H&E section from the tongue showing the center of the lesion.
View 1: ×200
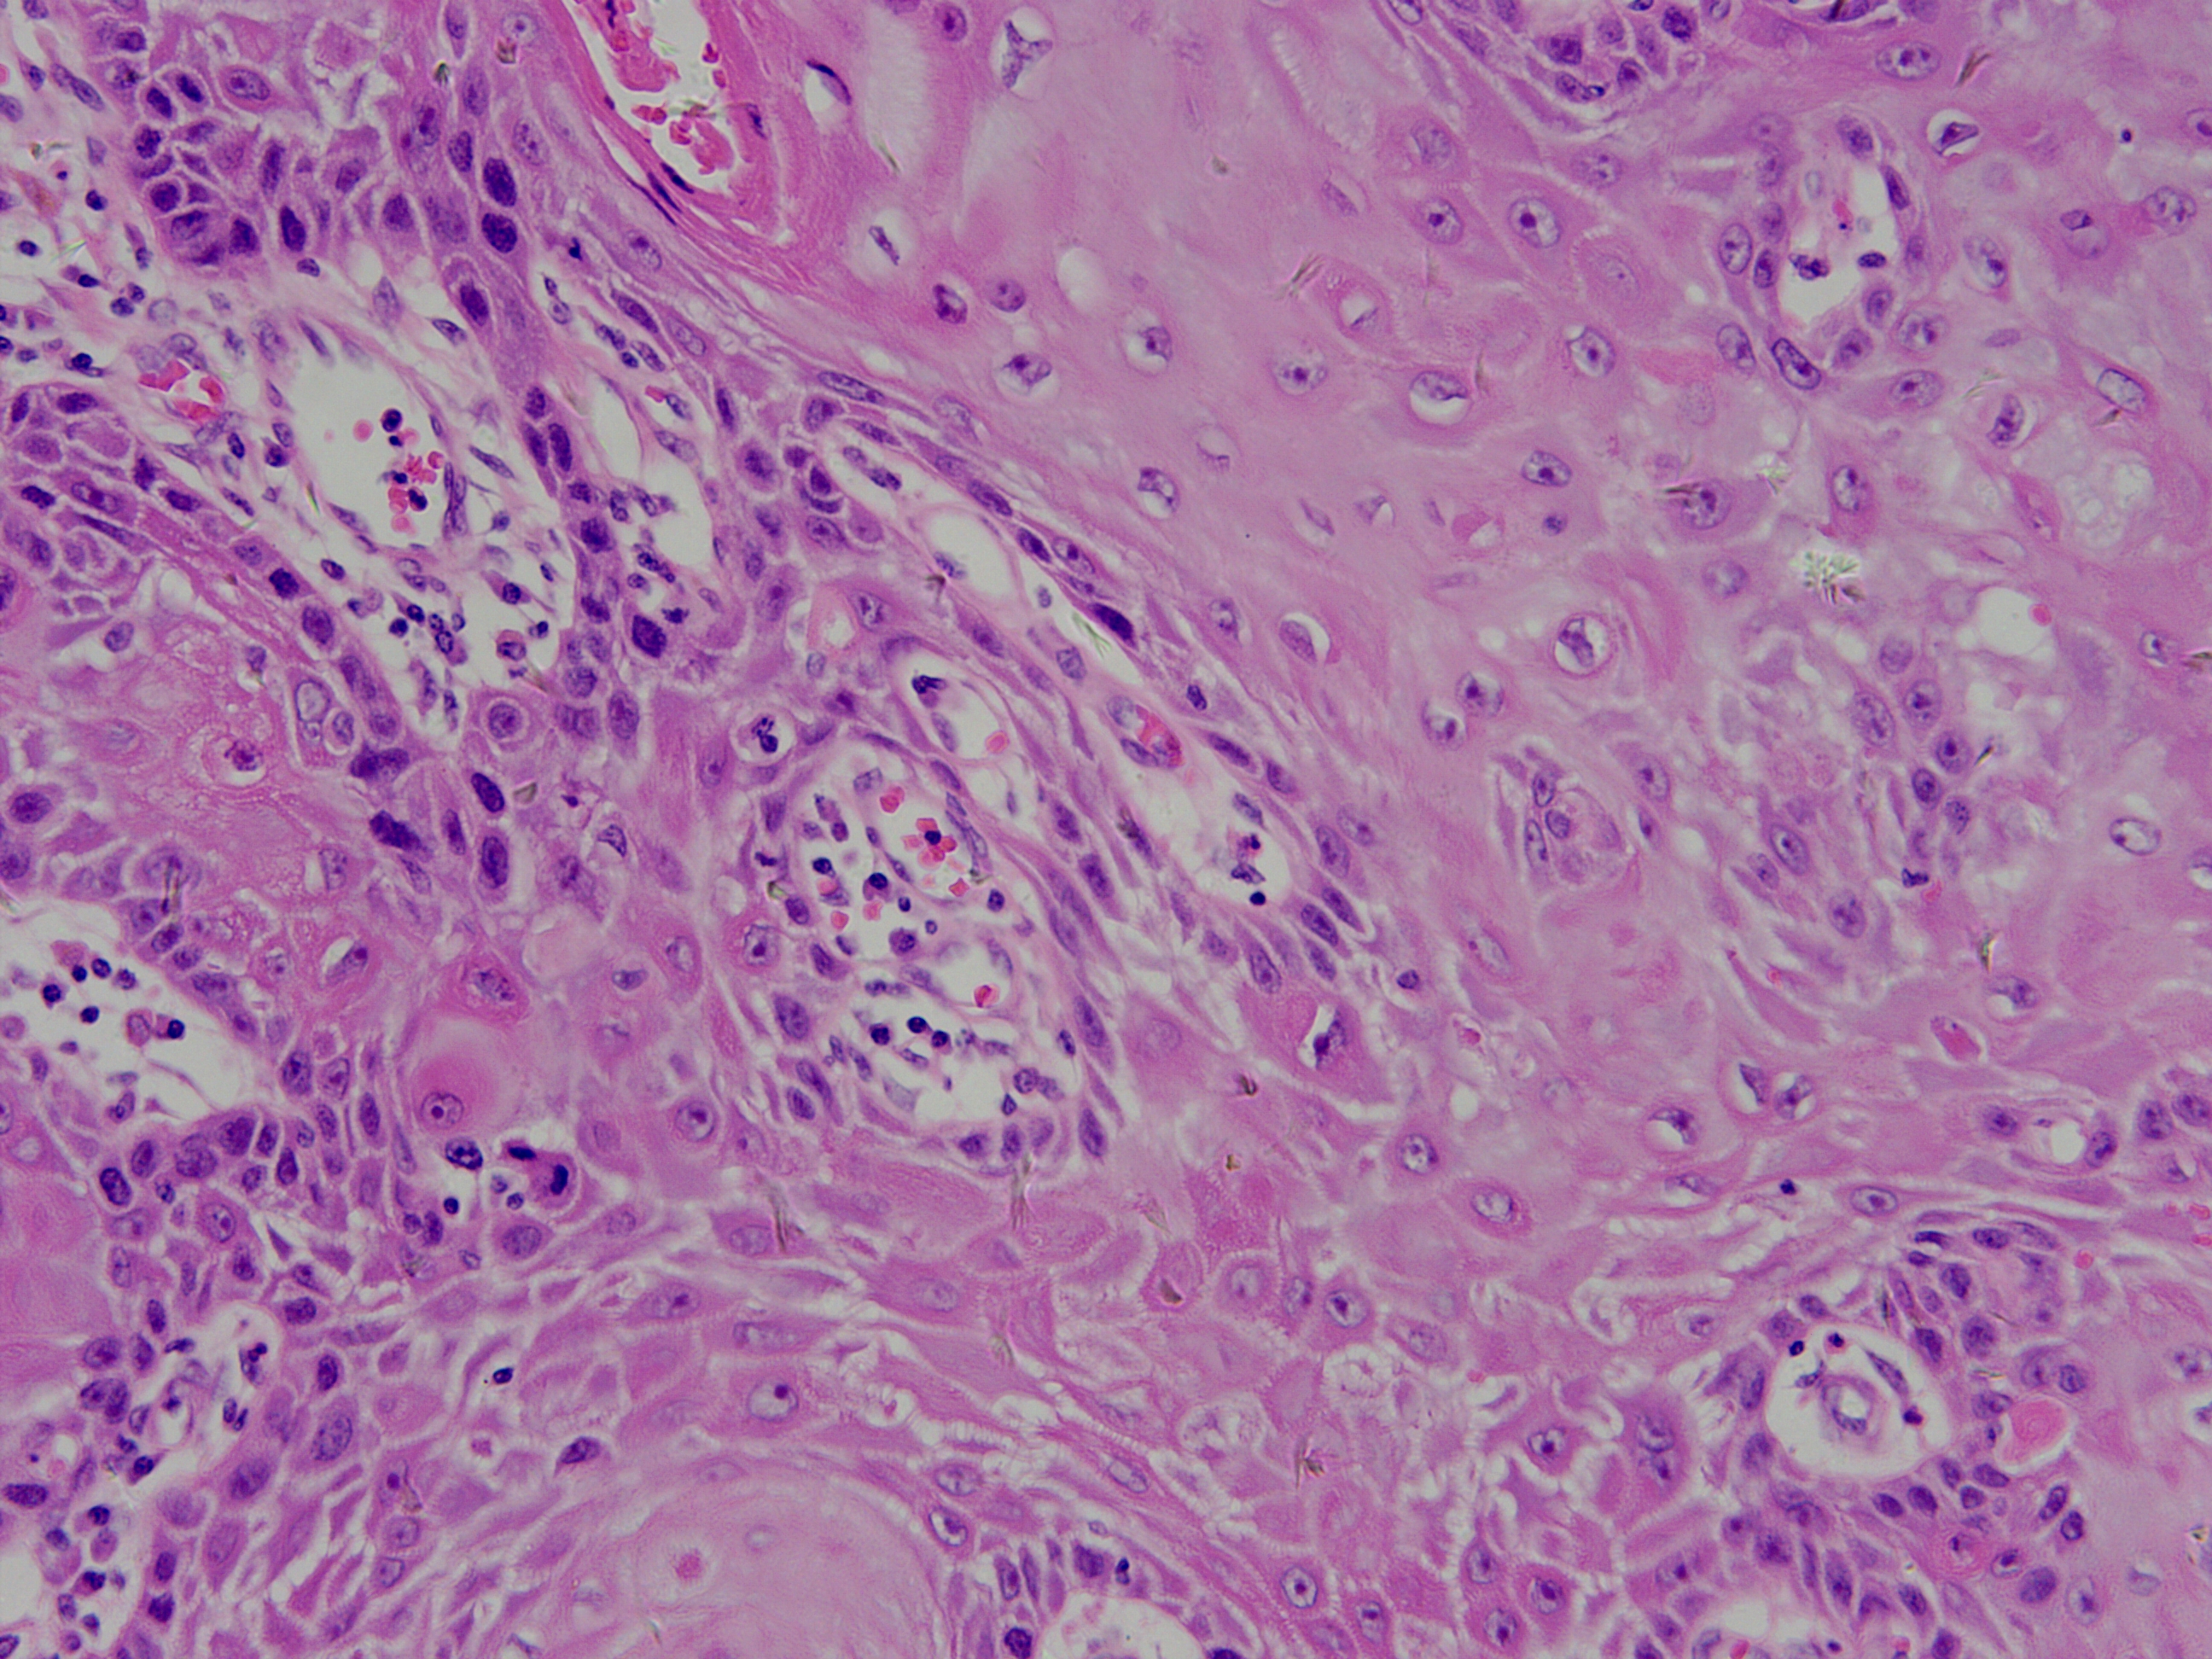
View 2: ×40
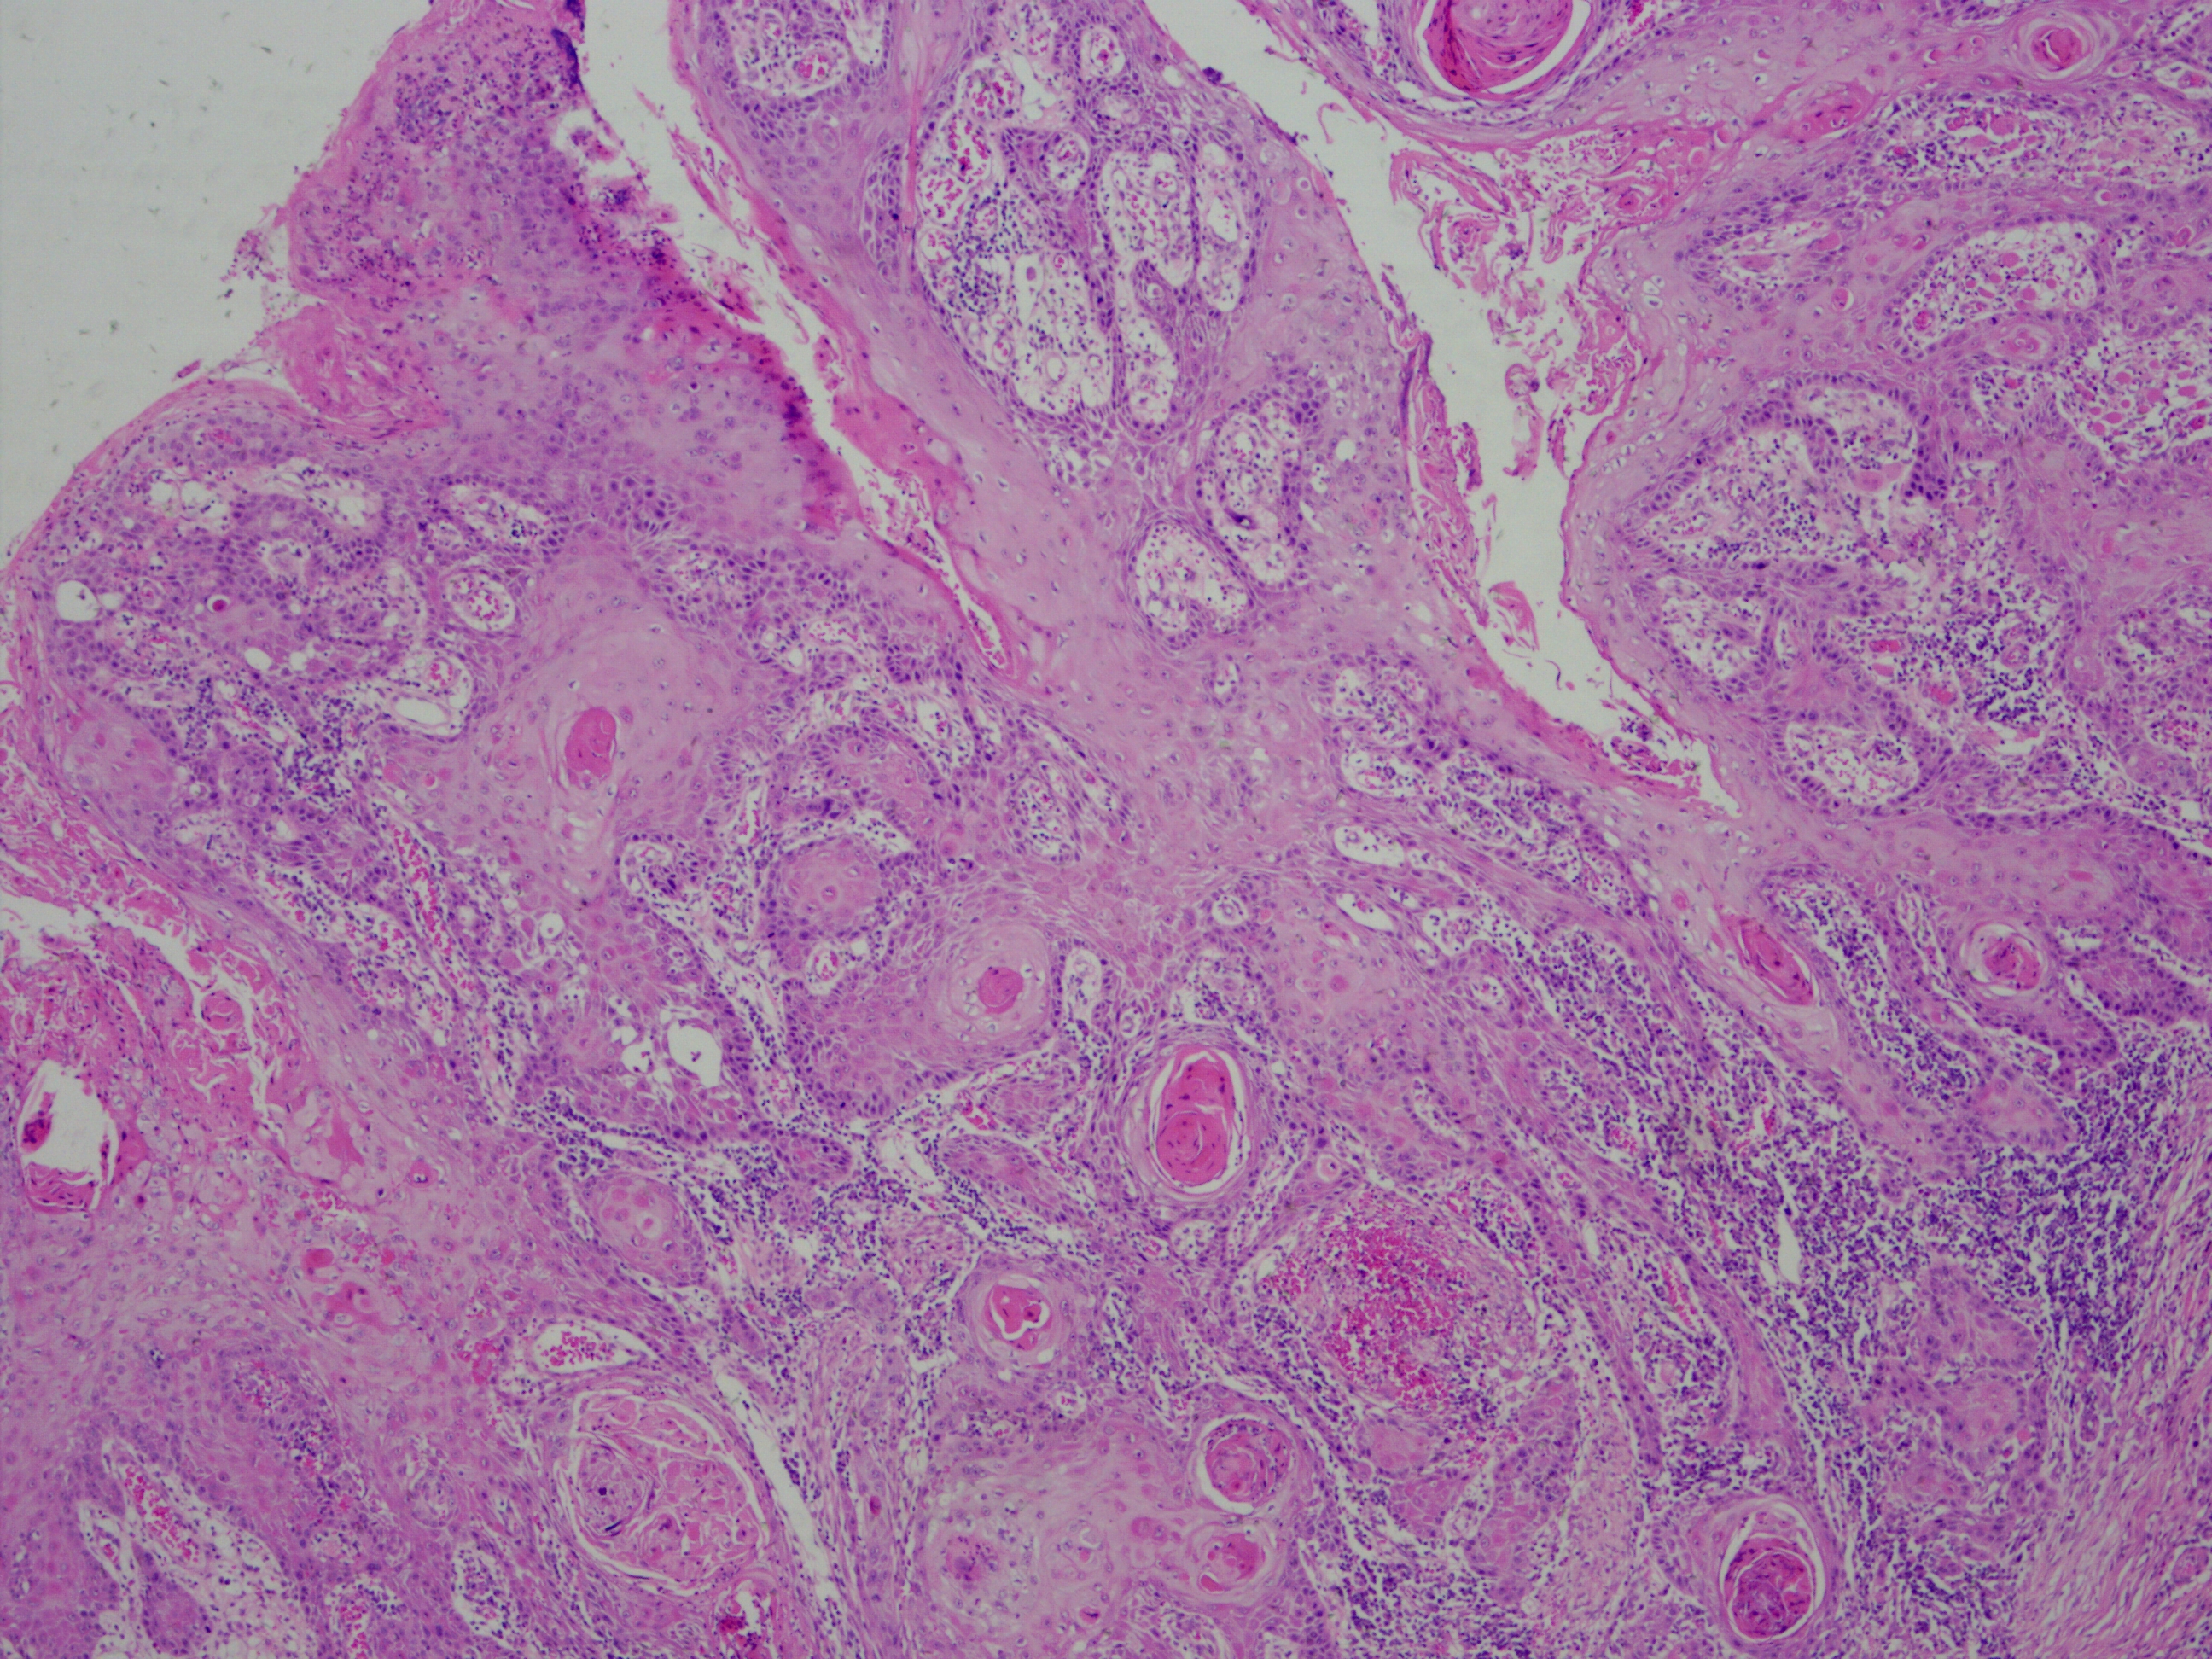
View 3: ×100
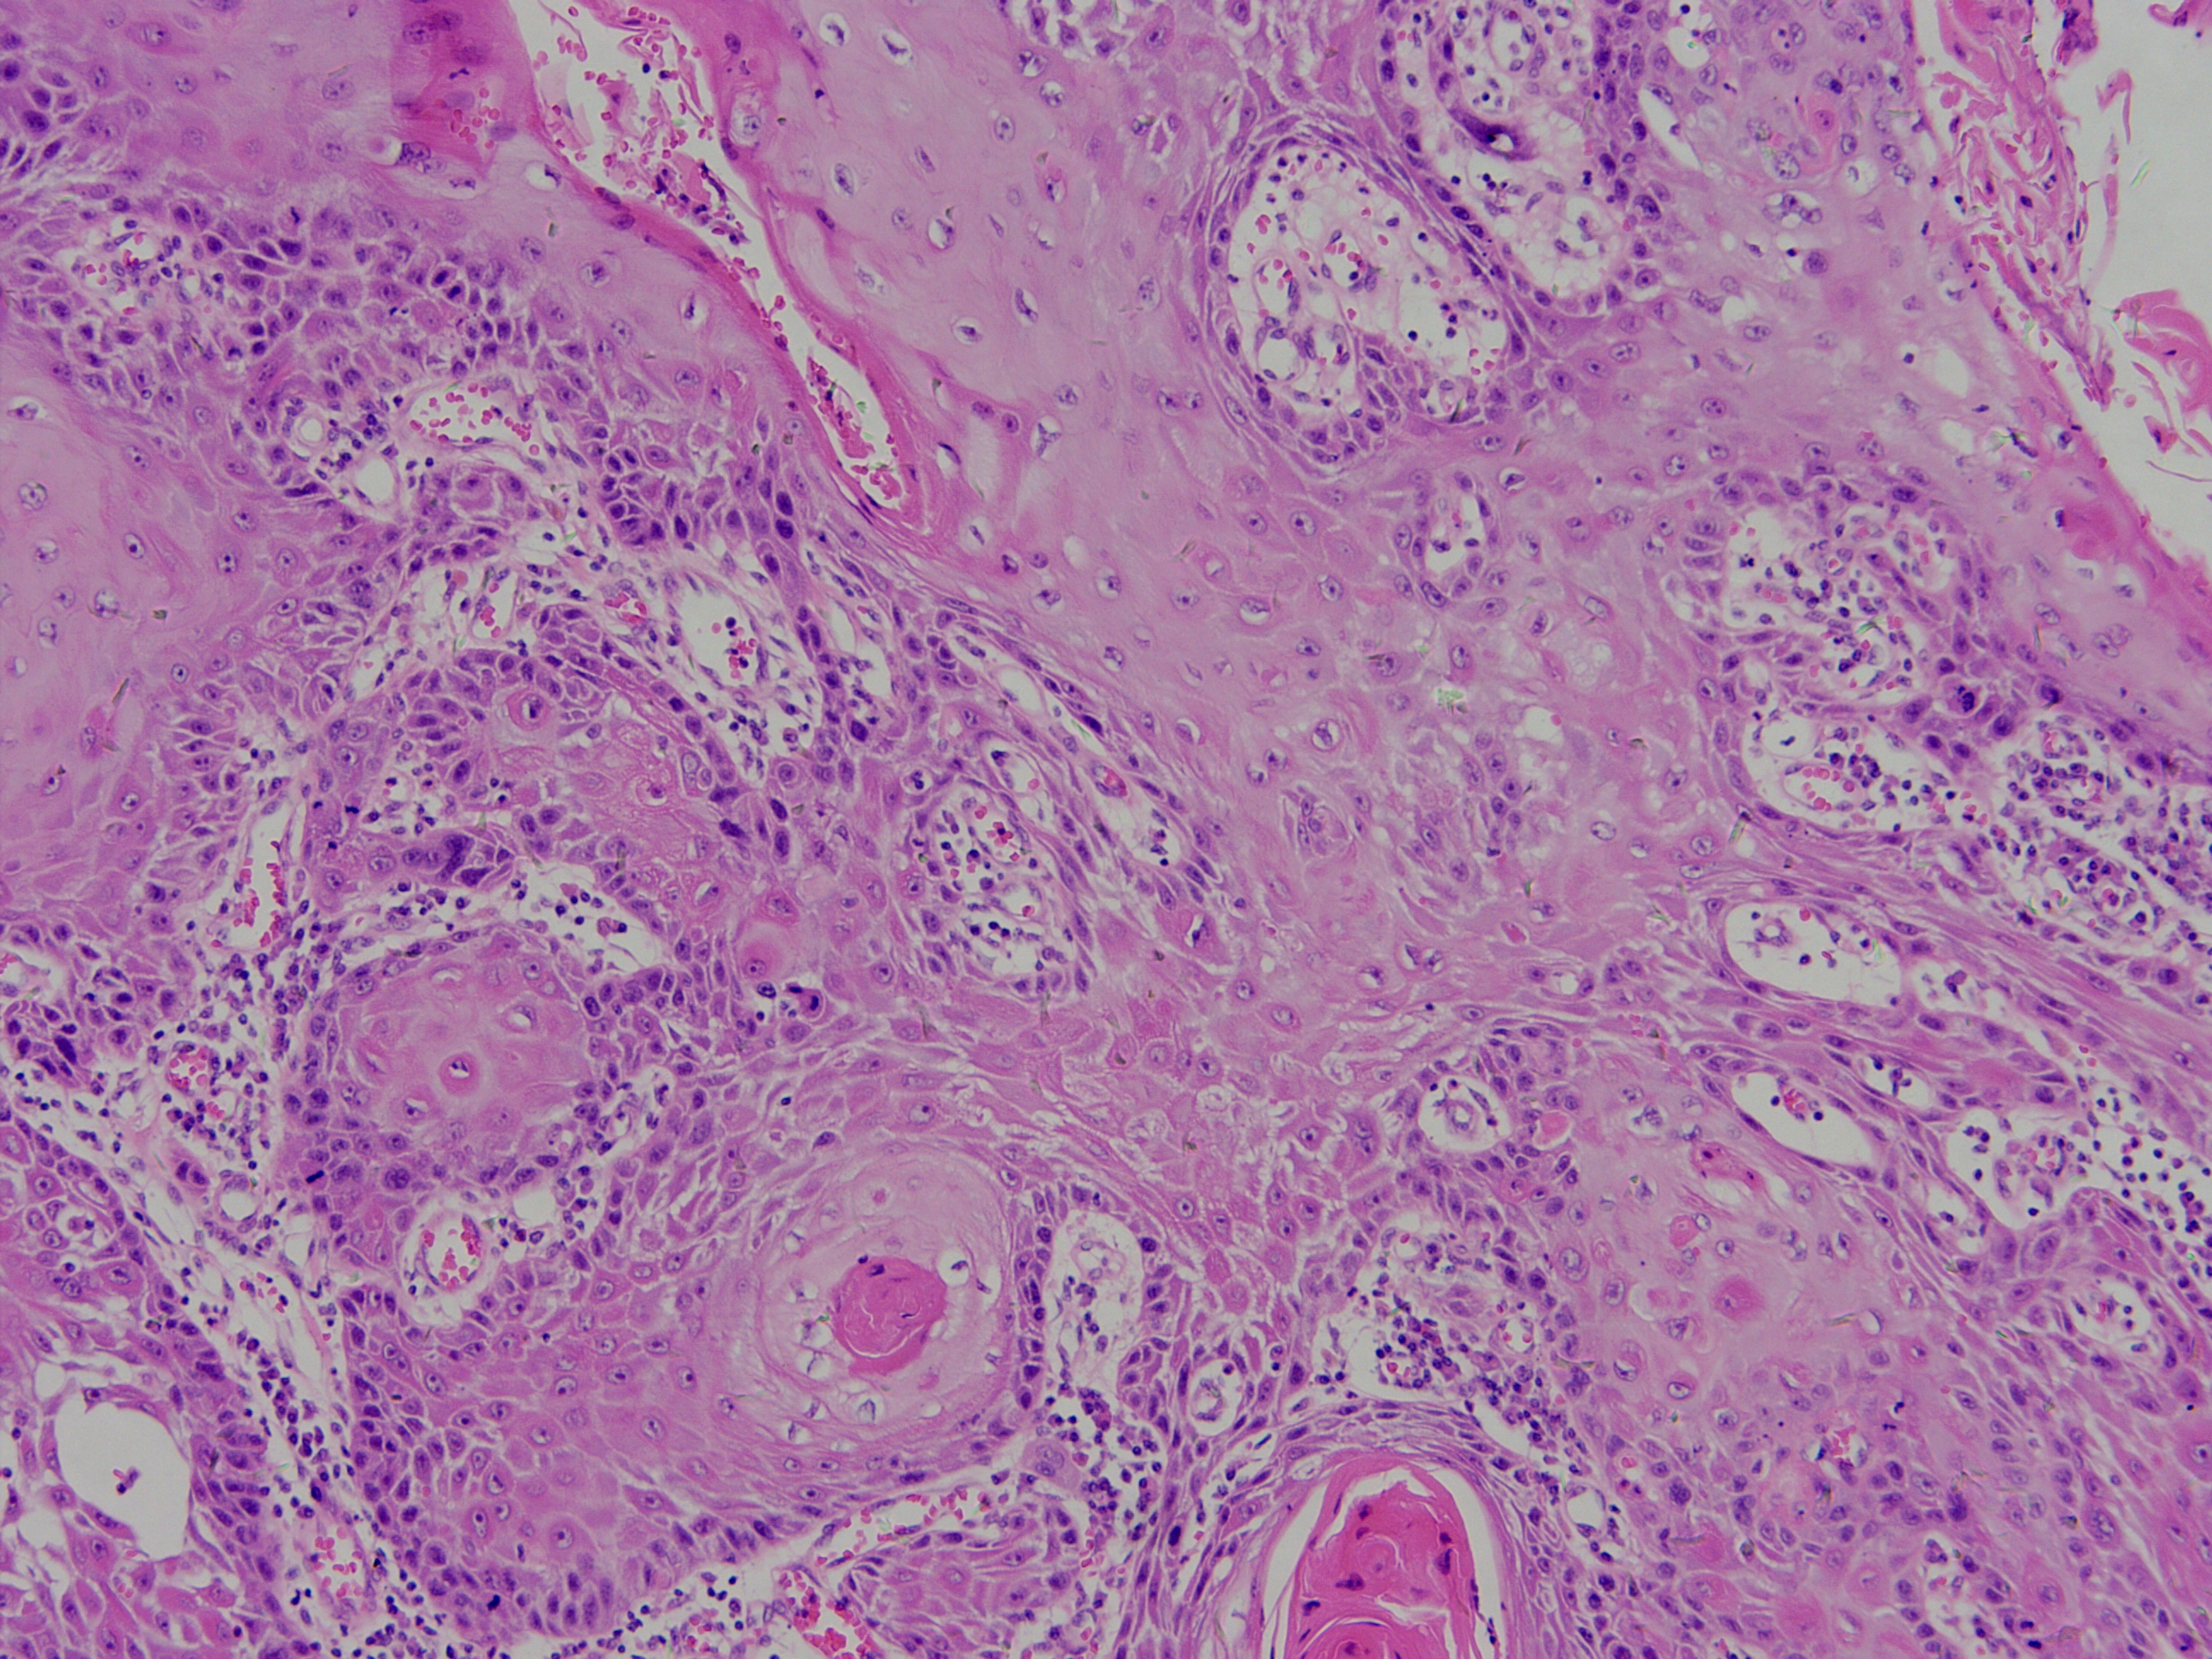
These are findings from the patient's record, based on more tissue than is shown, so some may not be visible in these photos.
Diagnosis: squamous cell carcinoma
Histologic grade: well differentiated
Intravascular tumor emboli: none recorded
Perineural invasion (PNI): none recorded
Metastasis to head and neck lymph nodes: yes
Surgical margin: negative